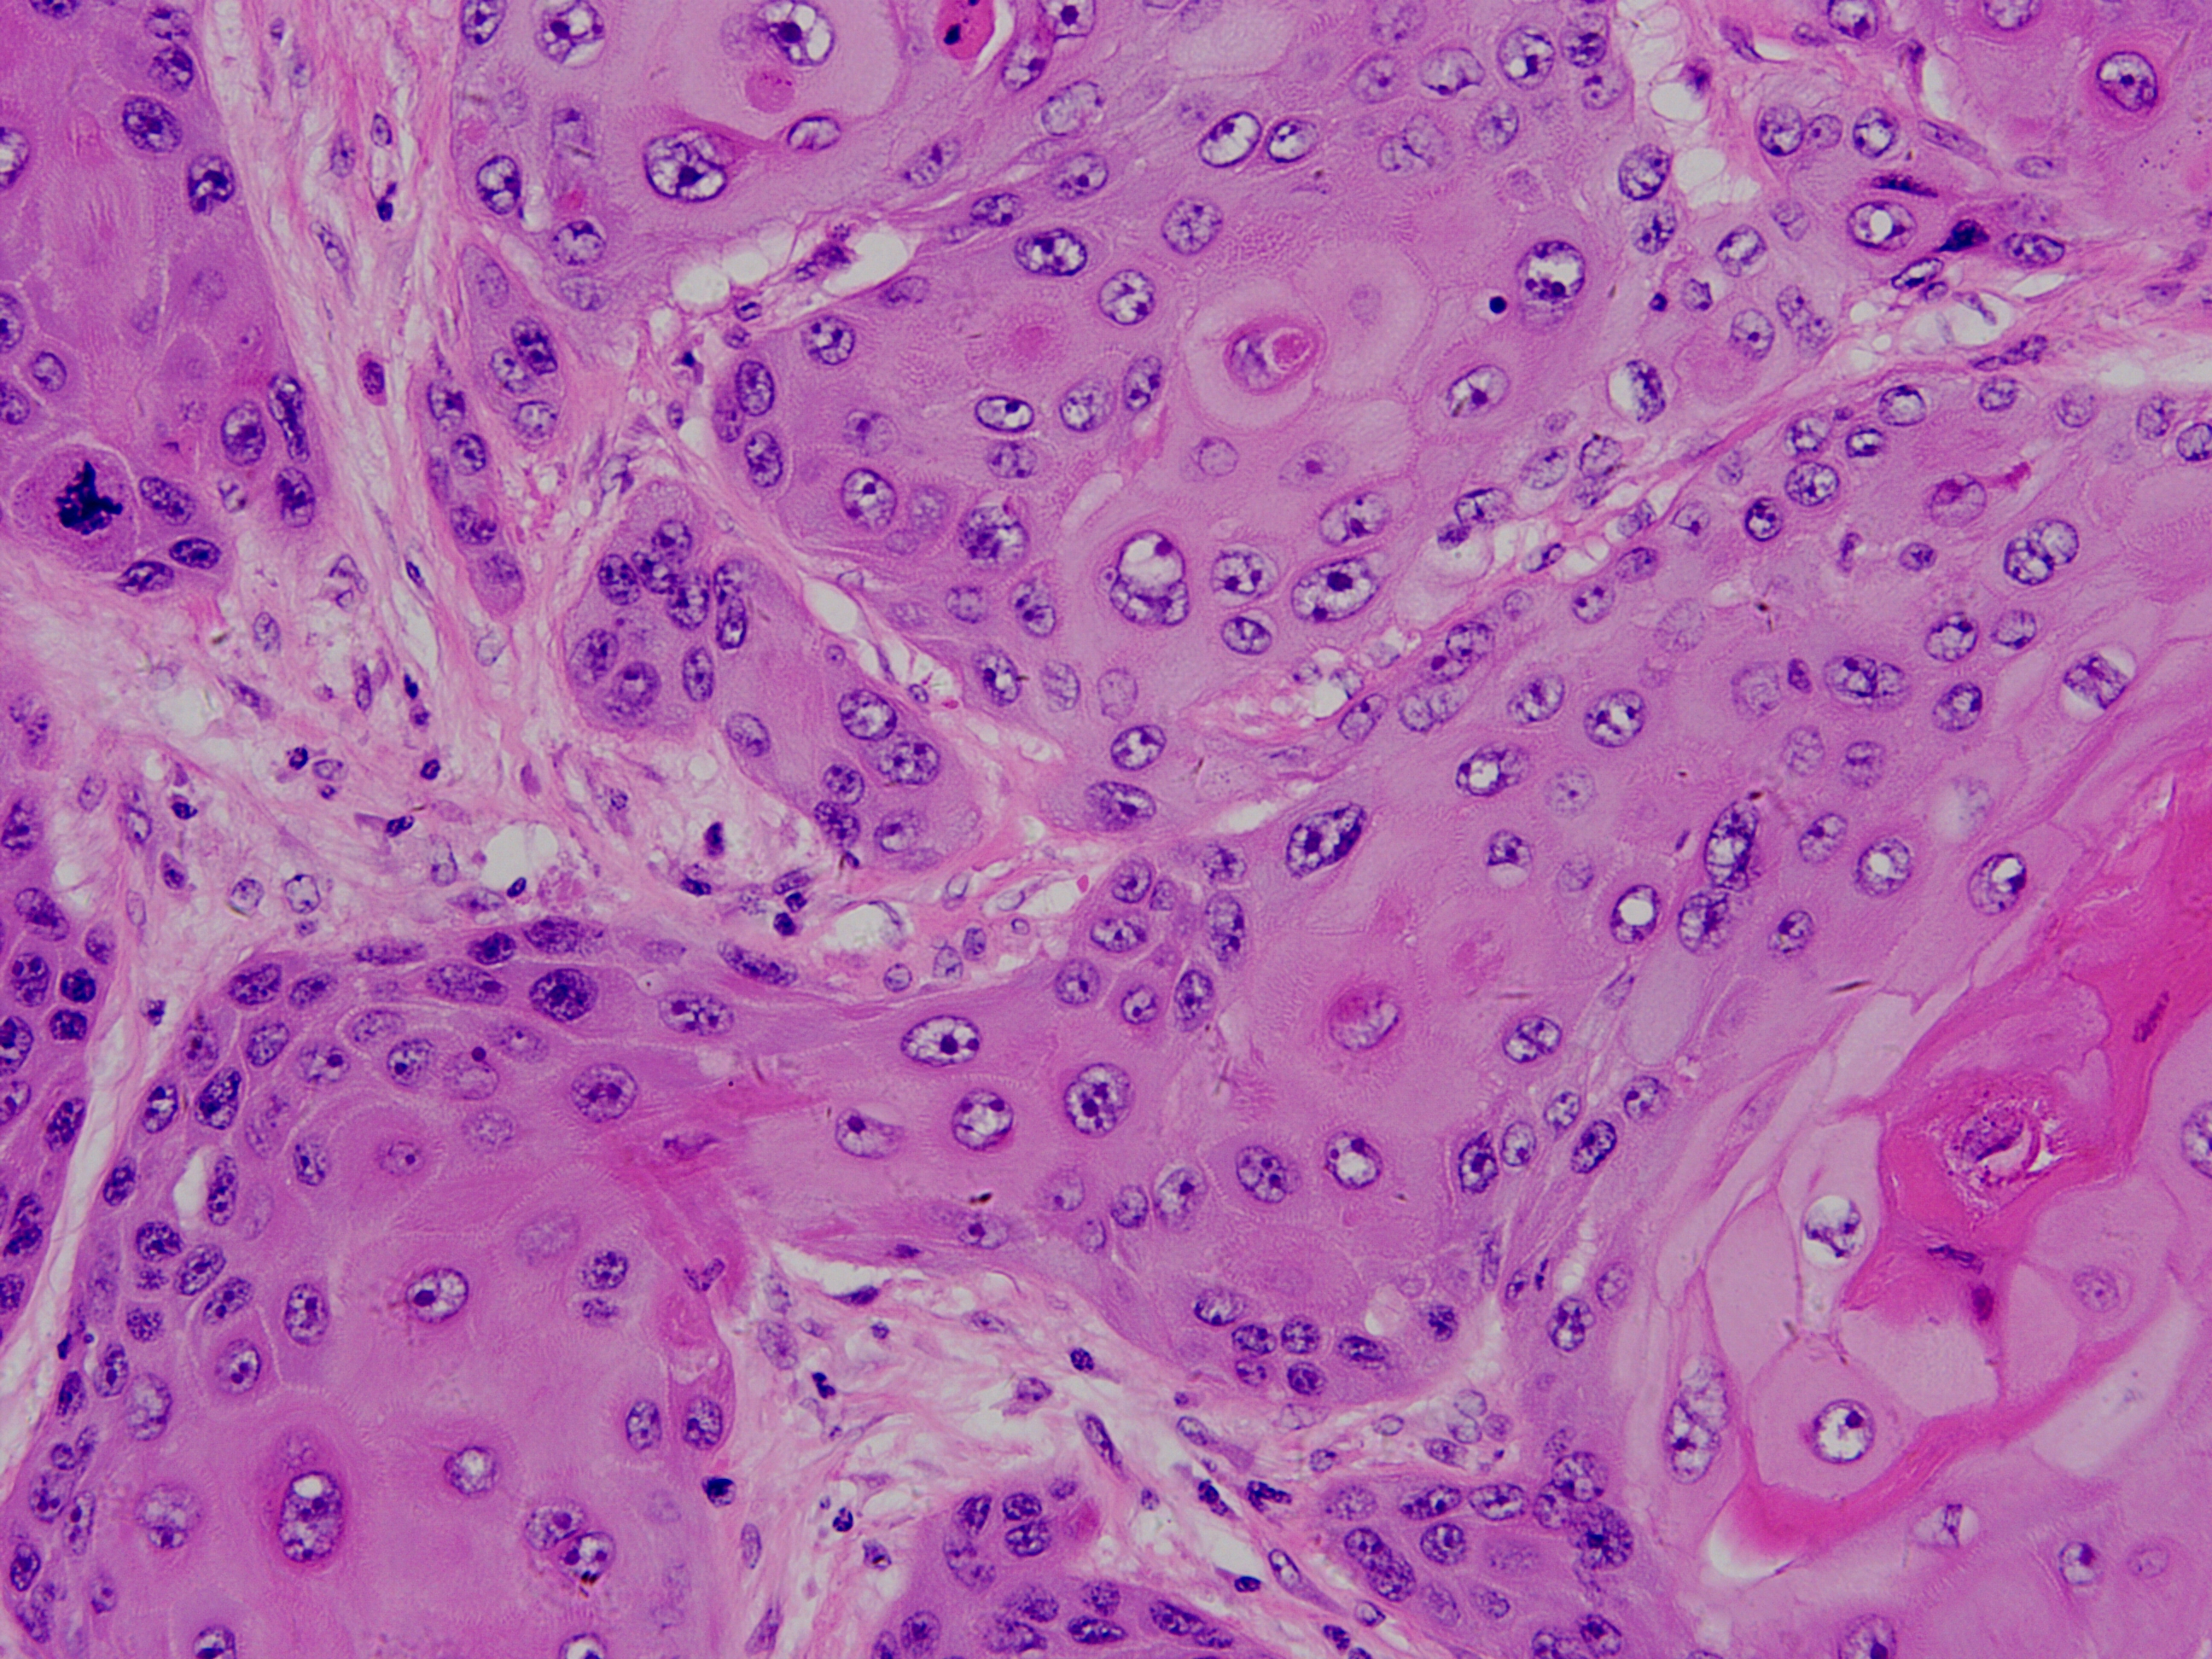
Figure 1. H&E, total magnification 200×.
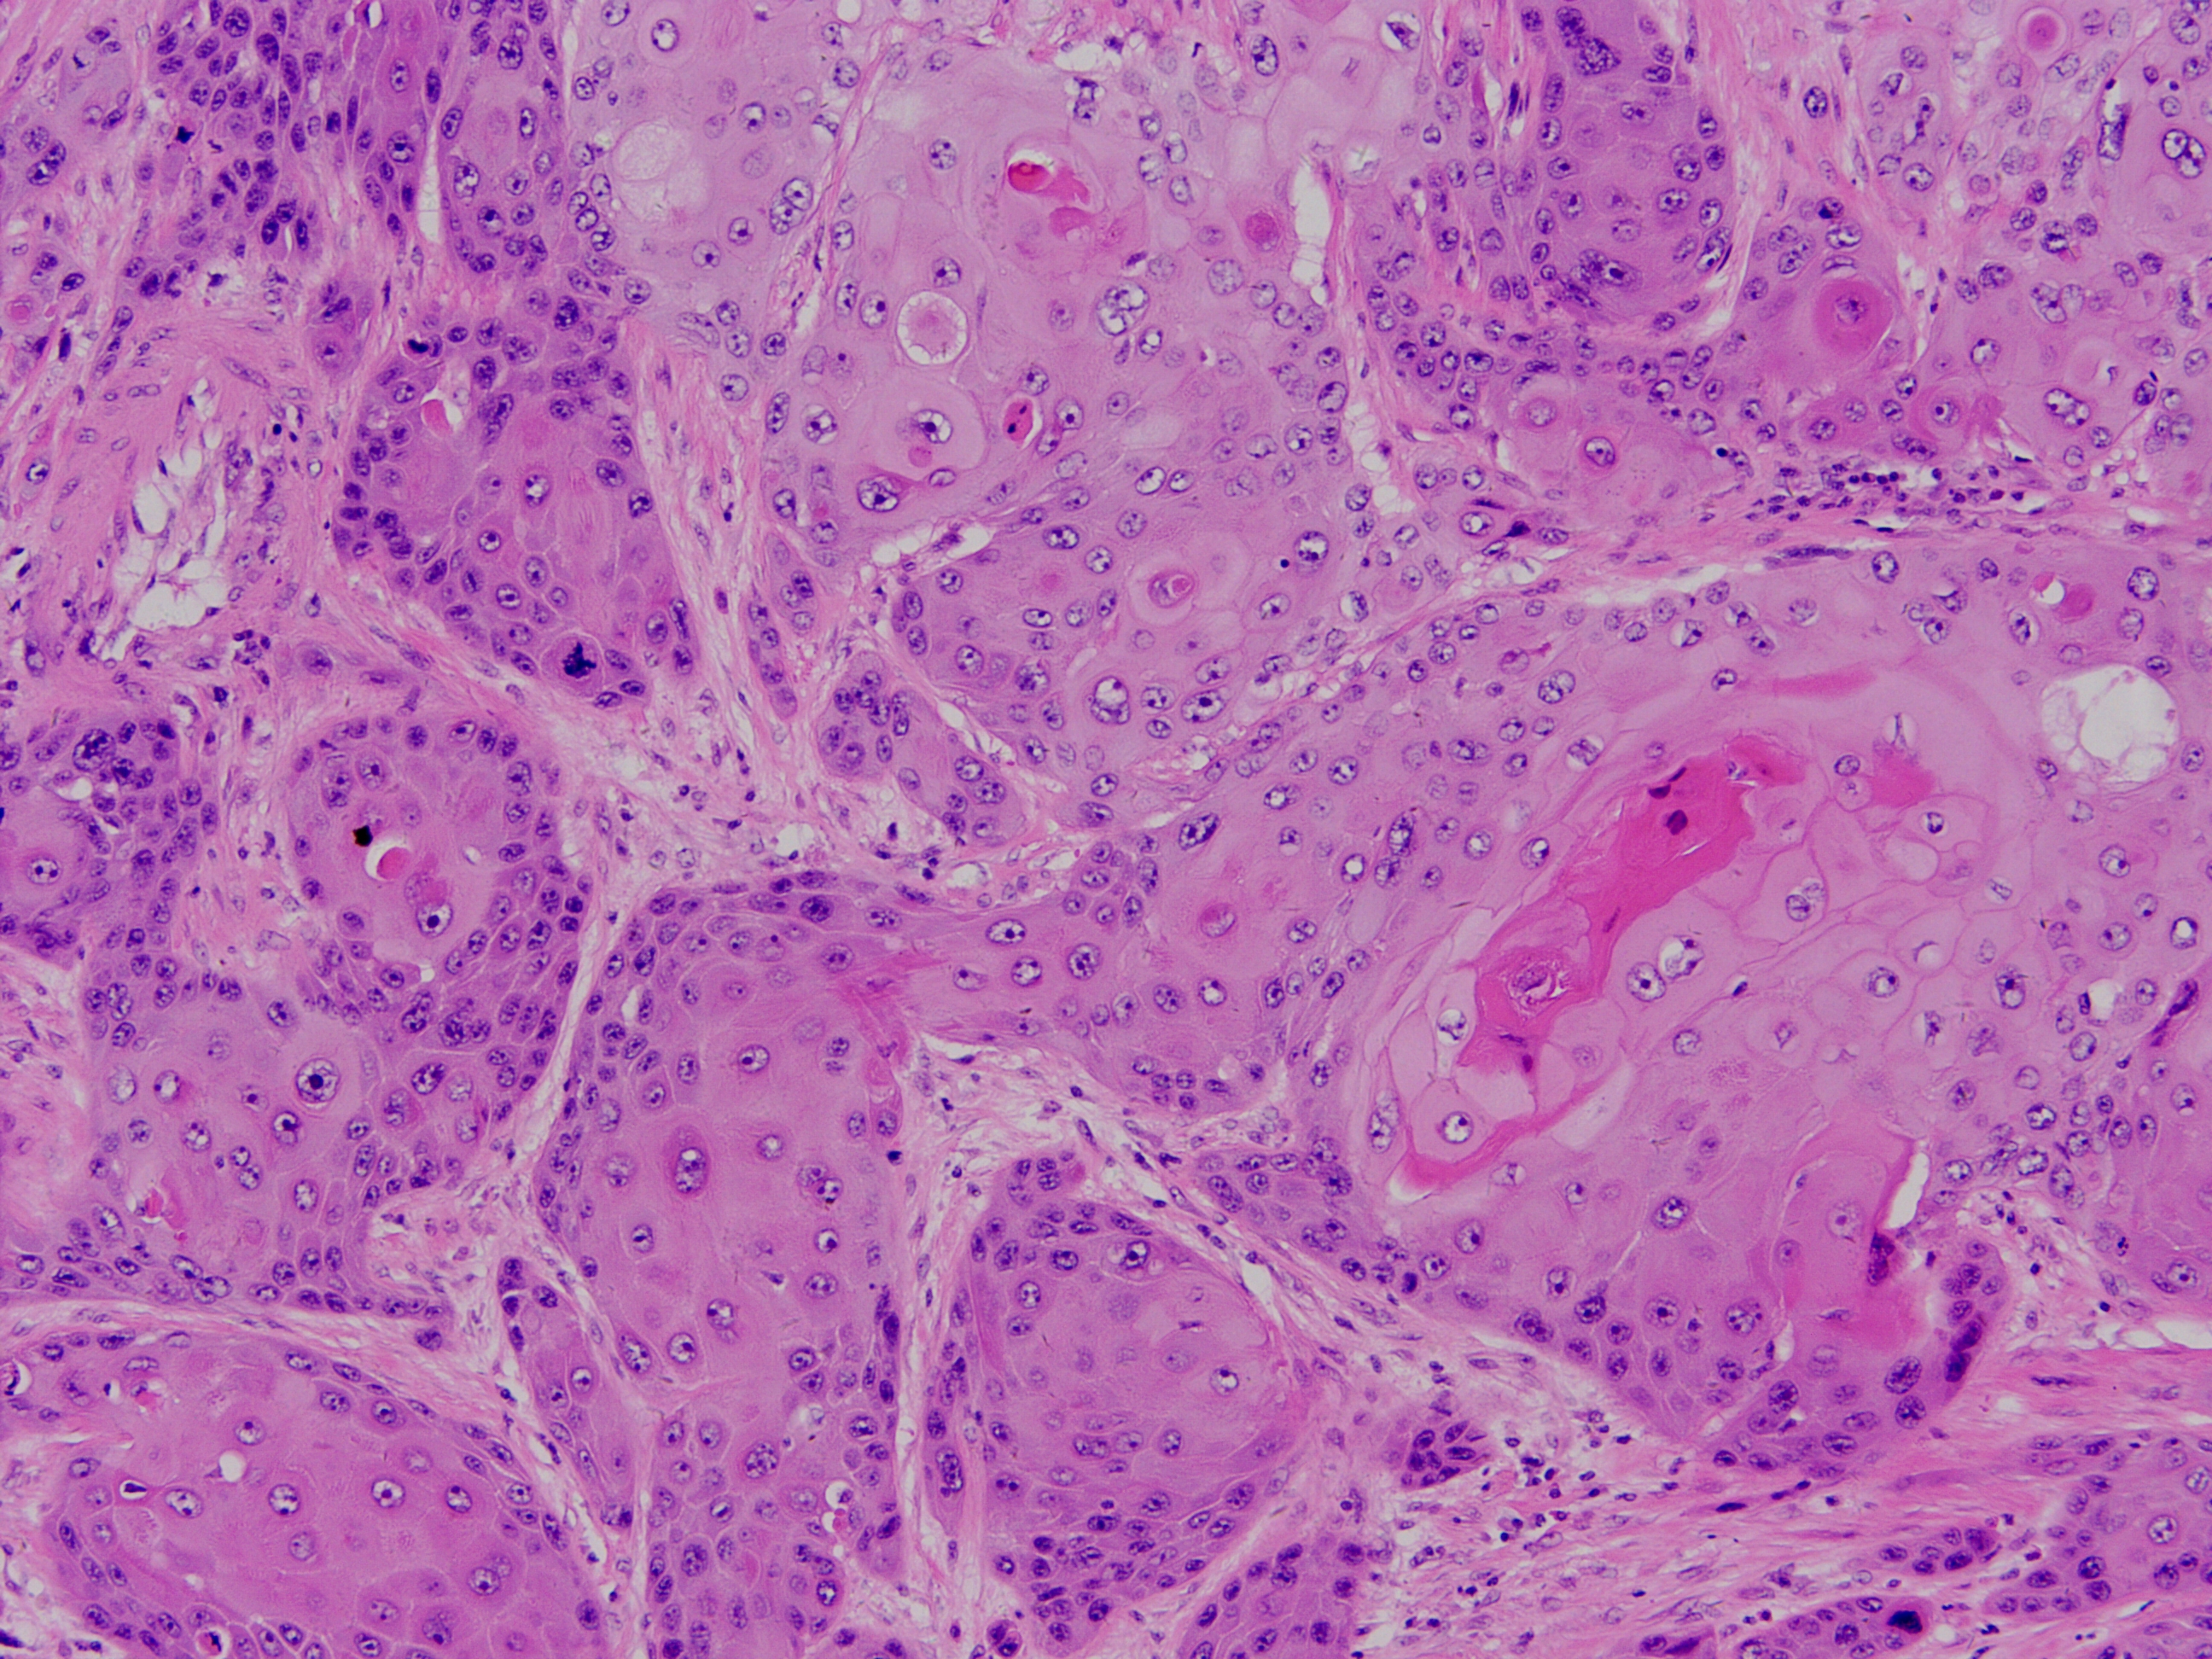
Figure 2. H&E, total magnification 100×.
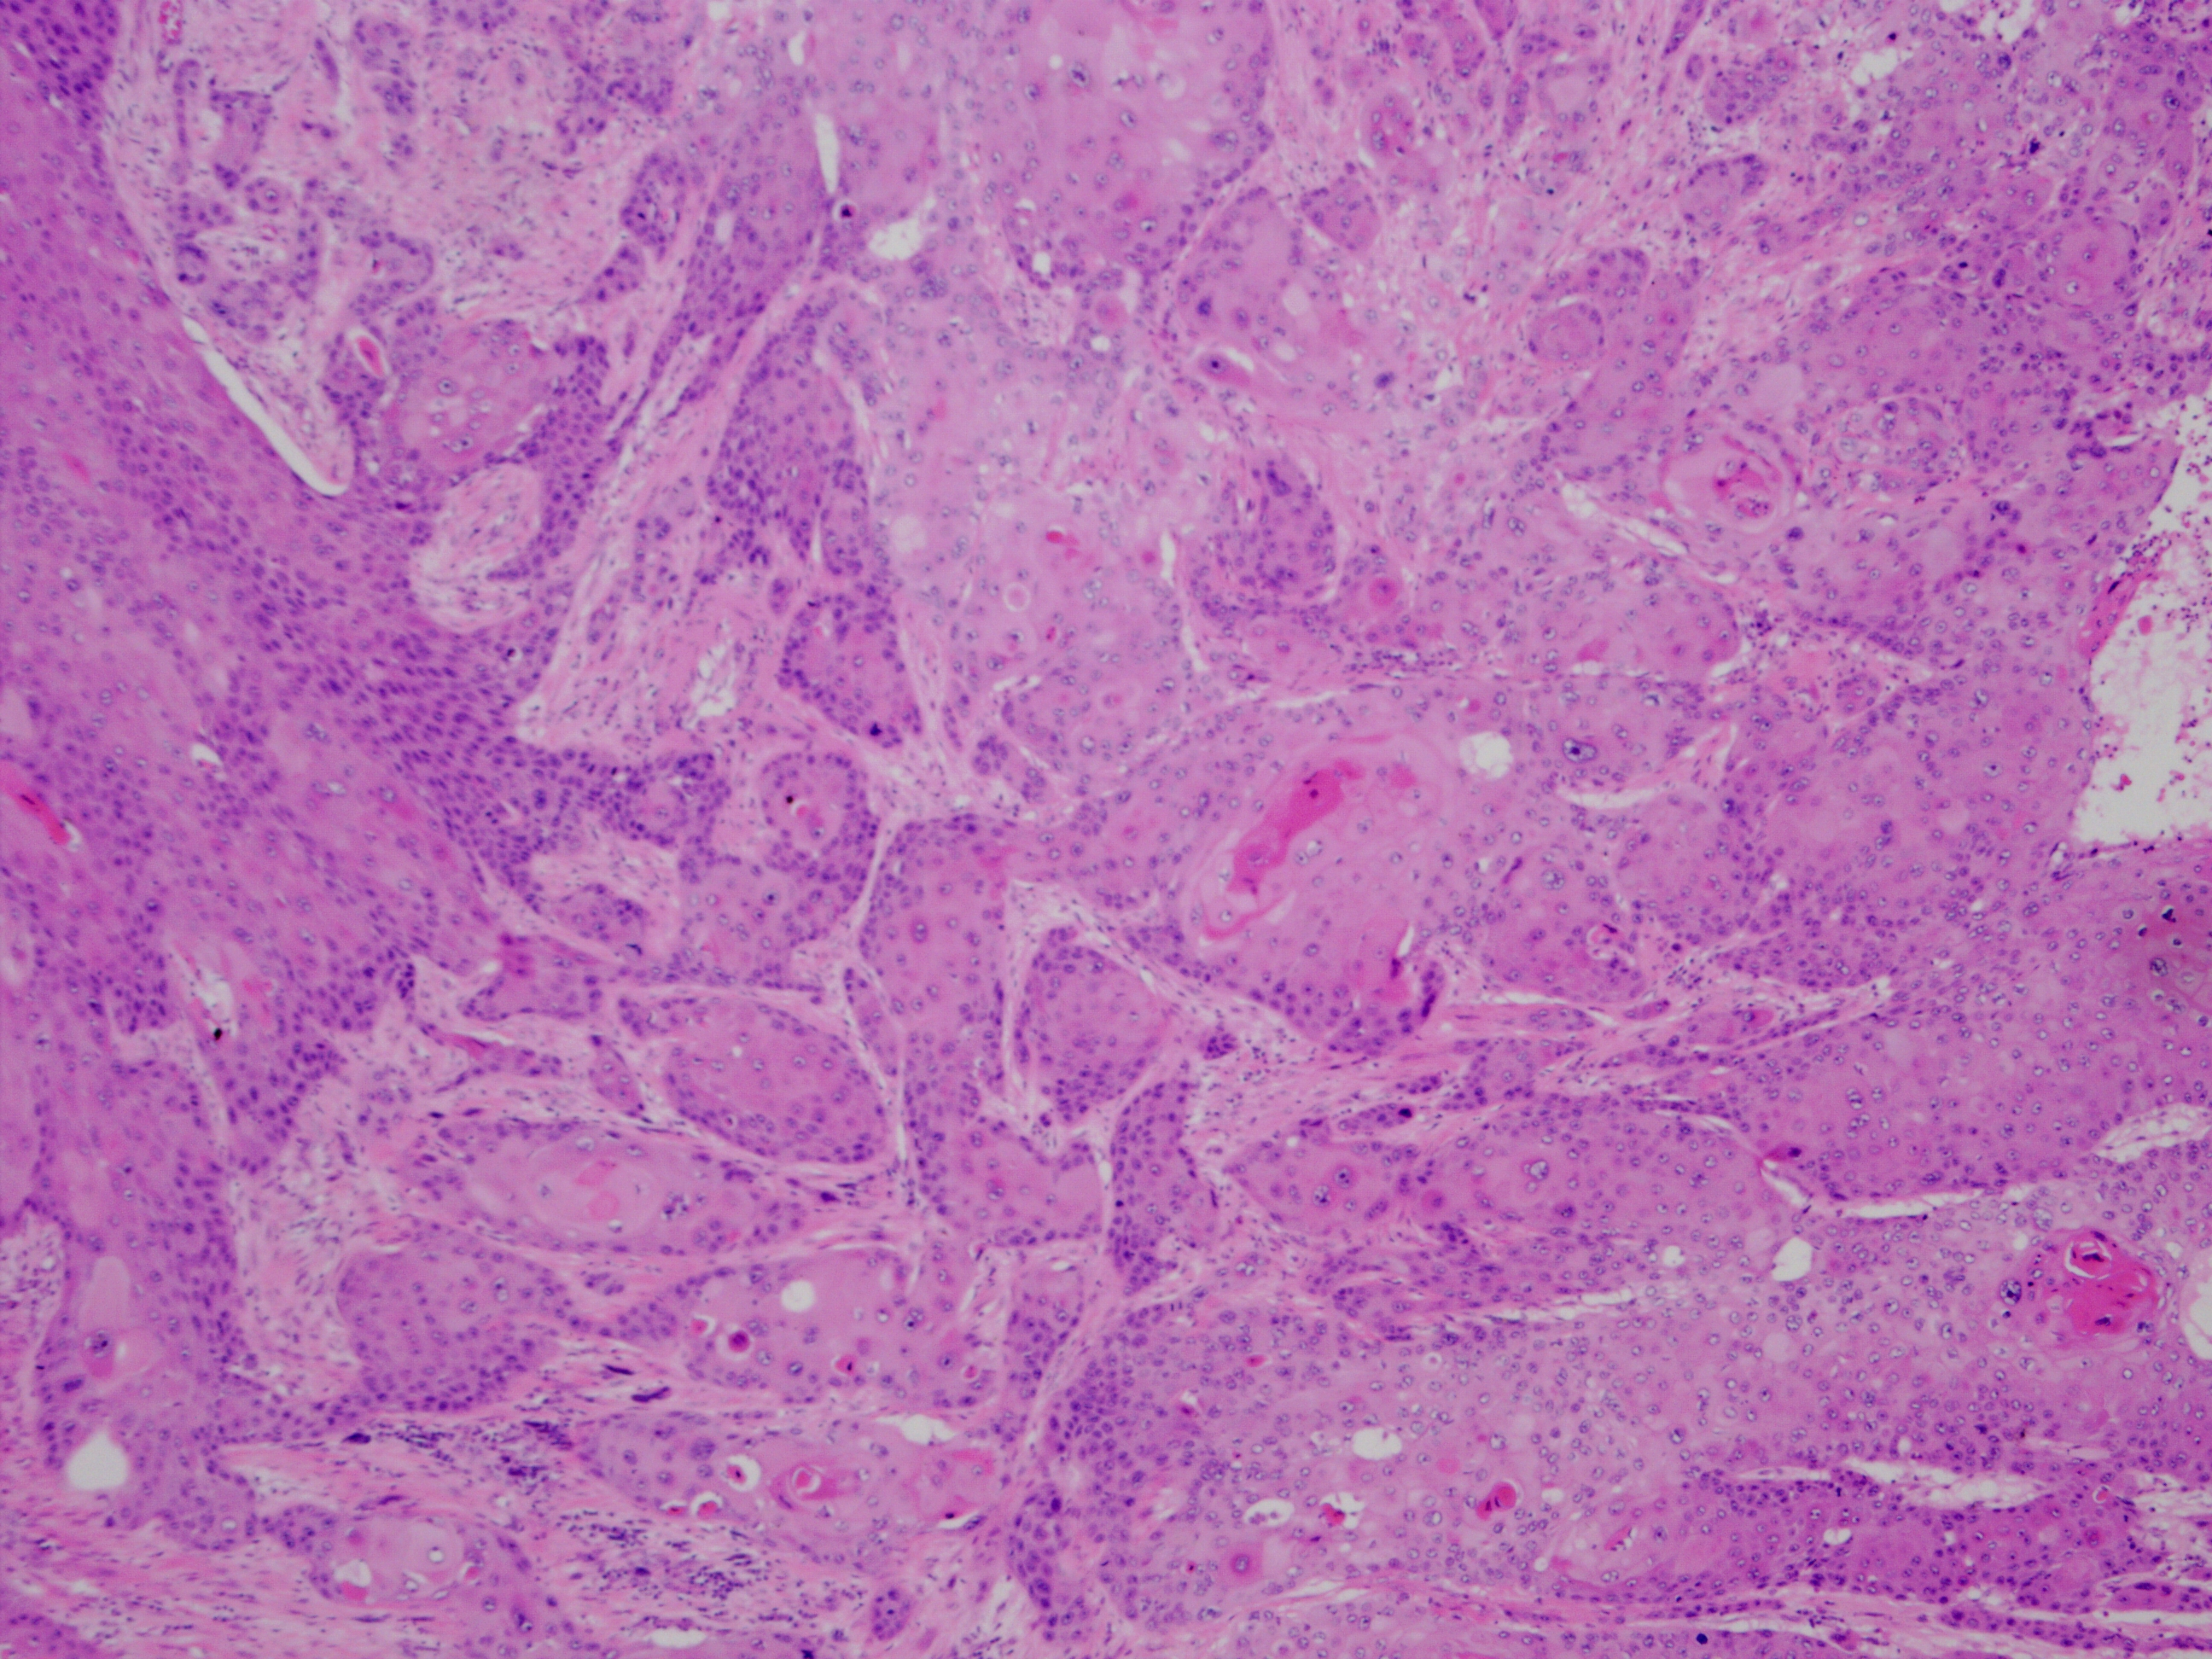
Figure 3. H&E, total magnification 40×.
Light microscopy, hematoxylin and eosin stain, tissue from the tongue. In view is the center of the lesion.
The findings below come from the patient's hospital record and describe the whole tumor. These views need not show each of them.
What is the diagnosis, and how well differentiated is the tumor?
Oral squamous cell carcinoma, well differentiated.
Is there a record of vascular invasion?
No.
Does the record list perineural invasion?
Yes, this was recorded.
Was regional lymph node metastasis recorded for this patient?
No, none was recorded.
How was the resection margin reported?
Clear of tumor.